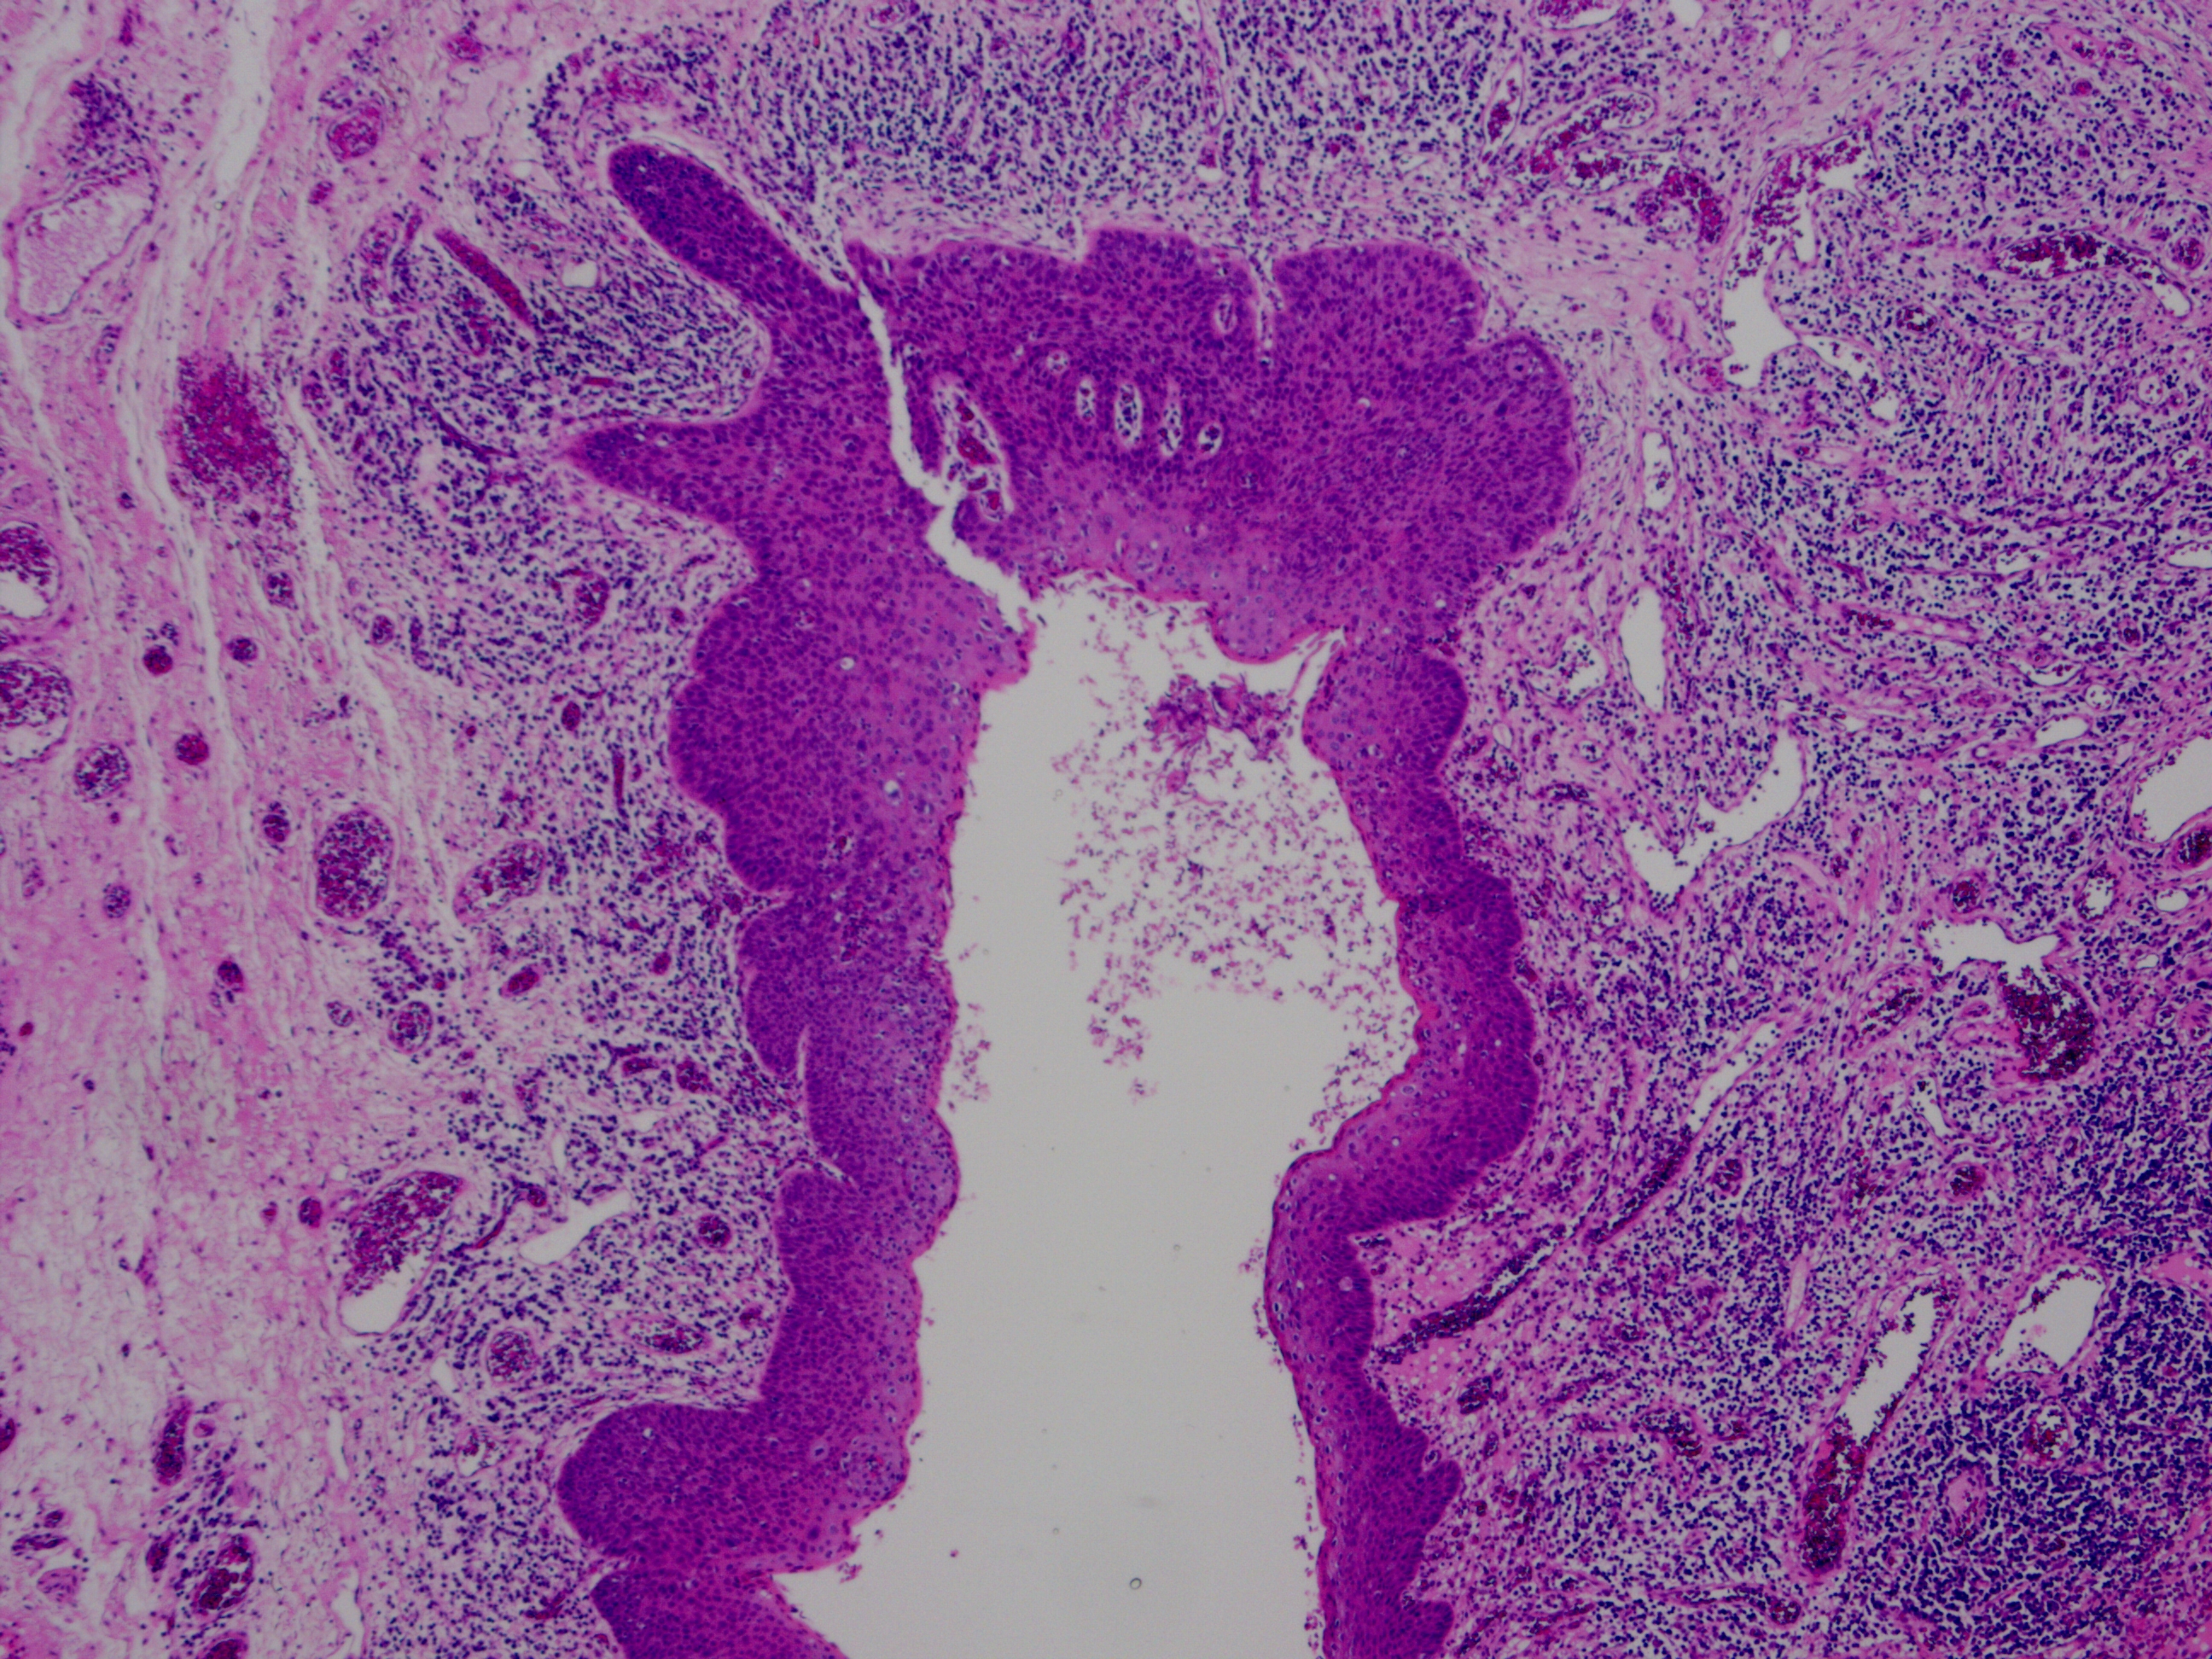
(H&E, original magnification ×40)
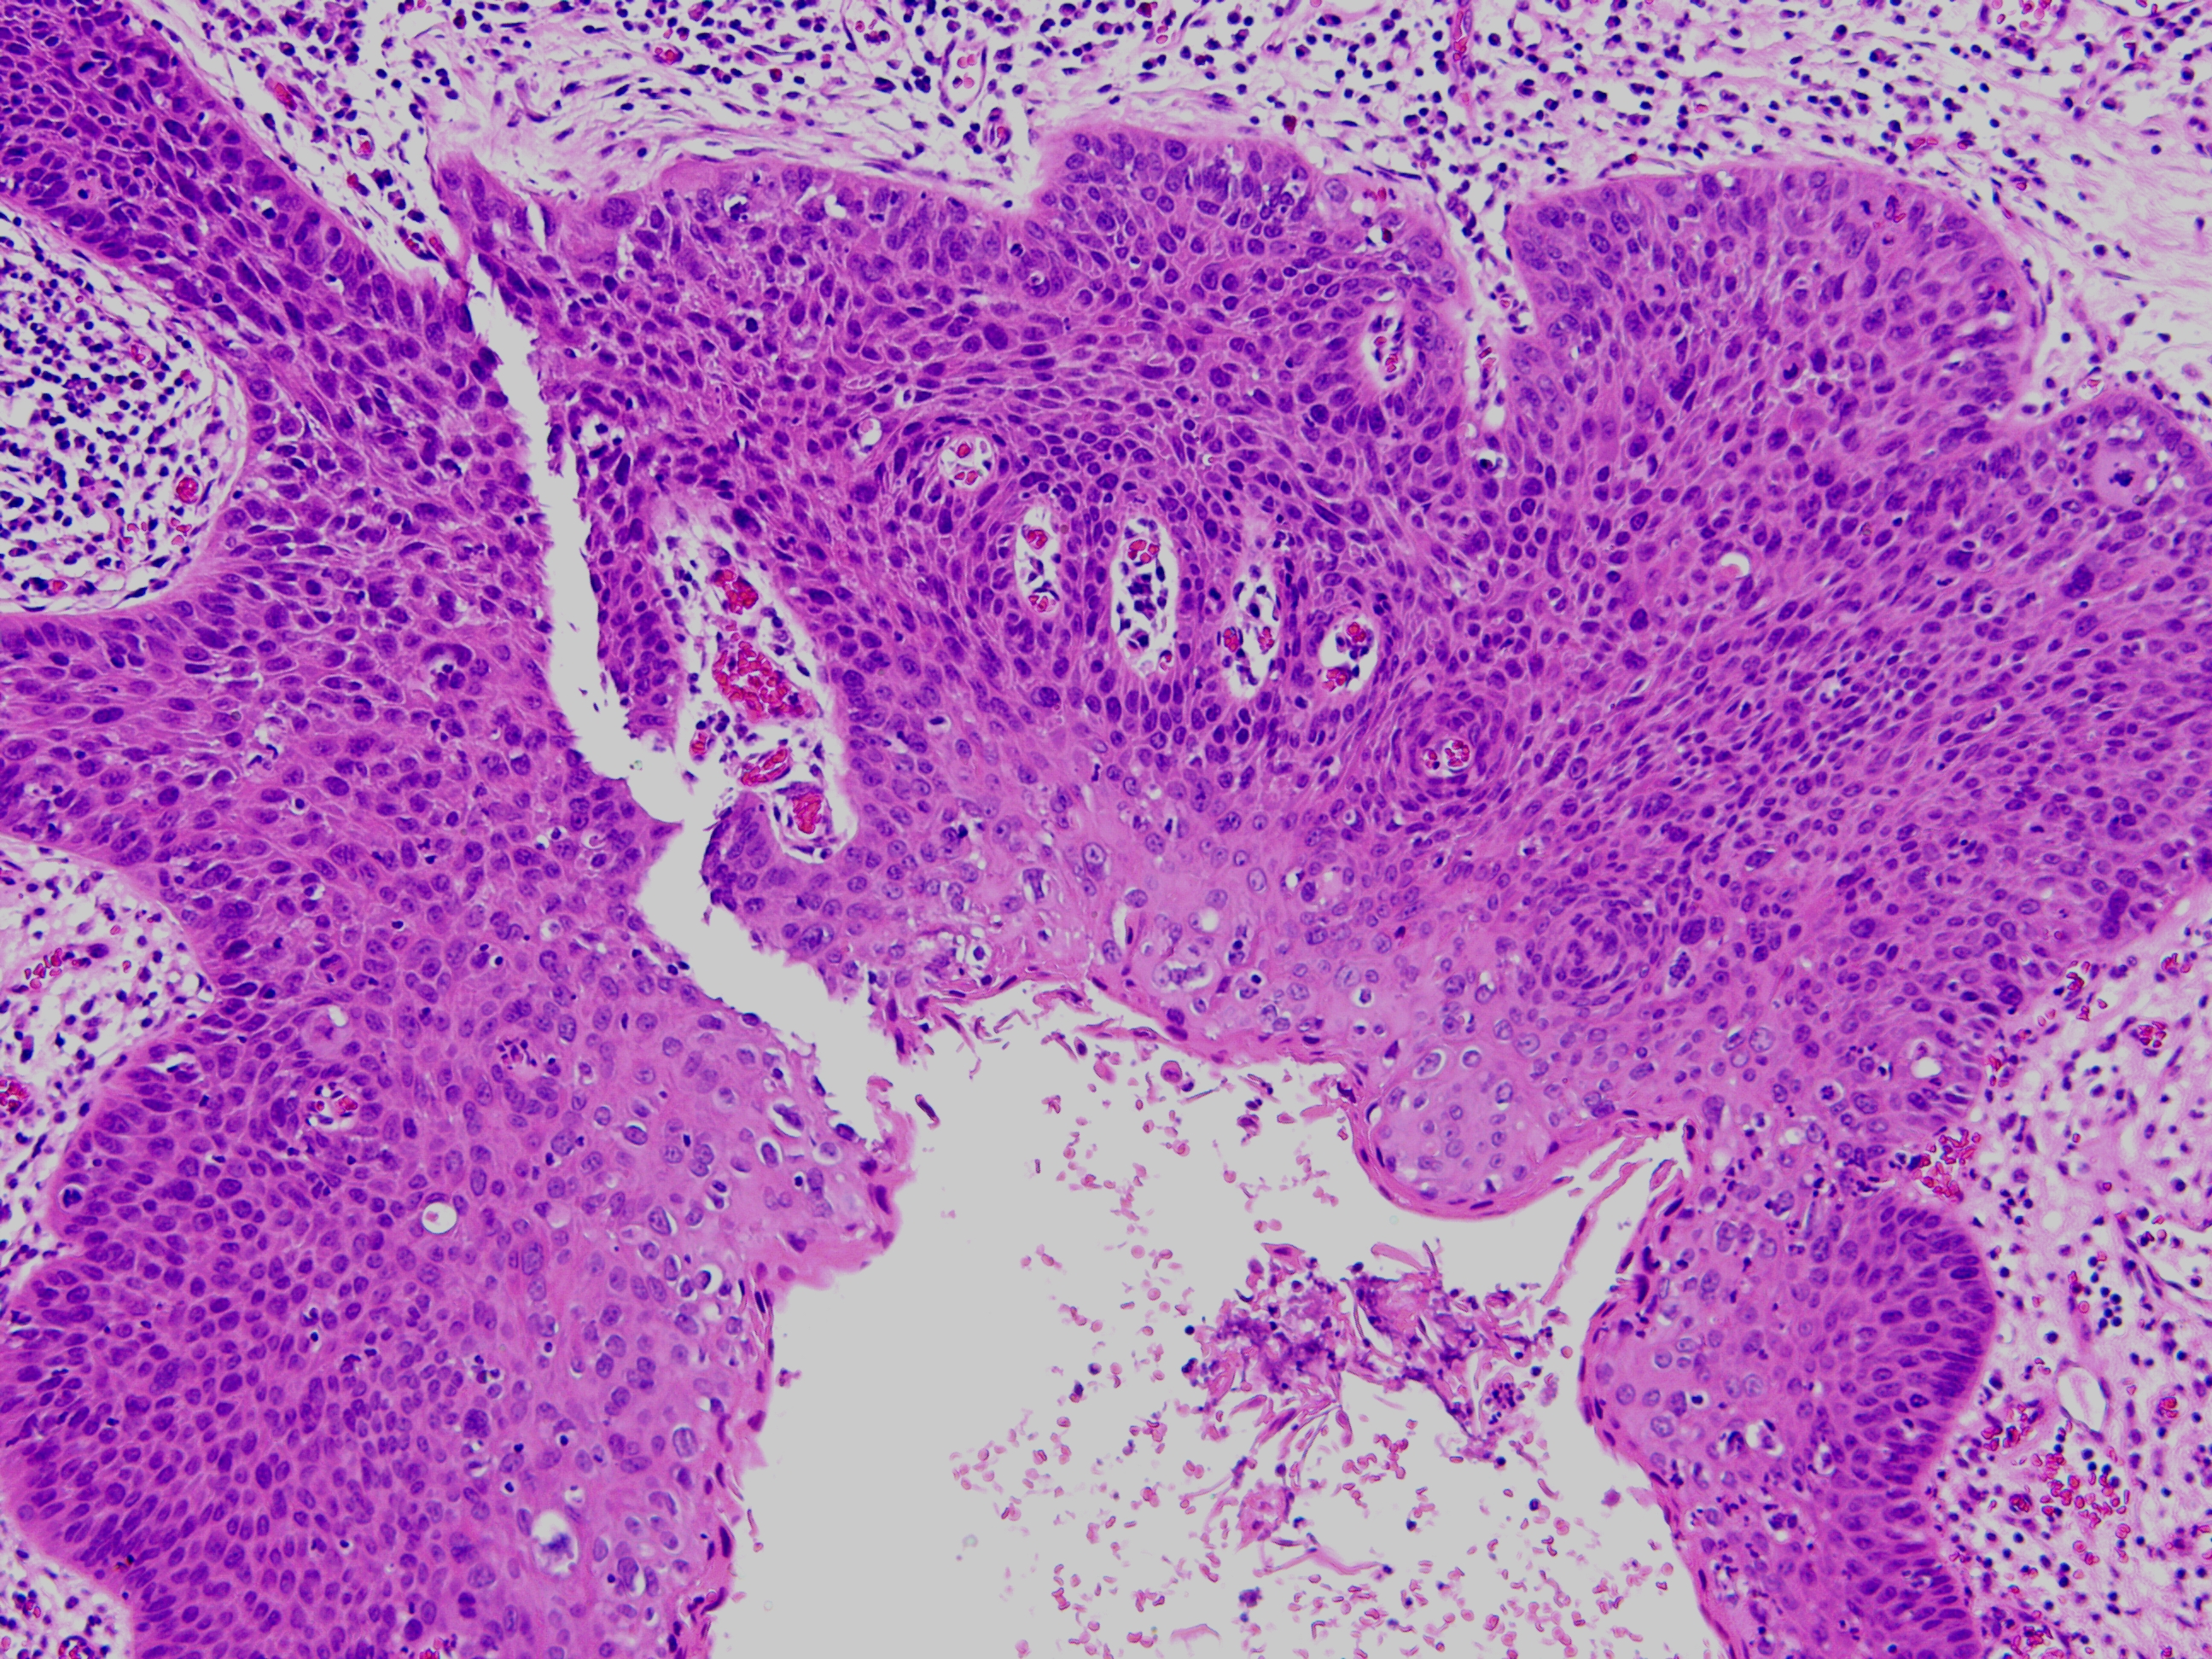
(H&E, original magnification ×100)
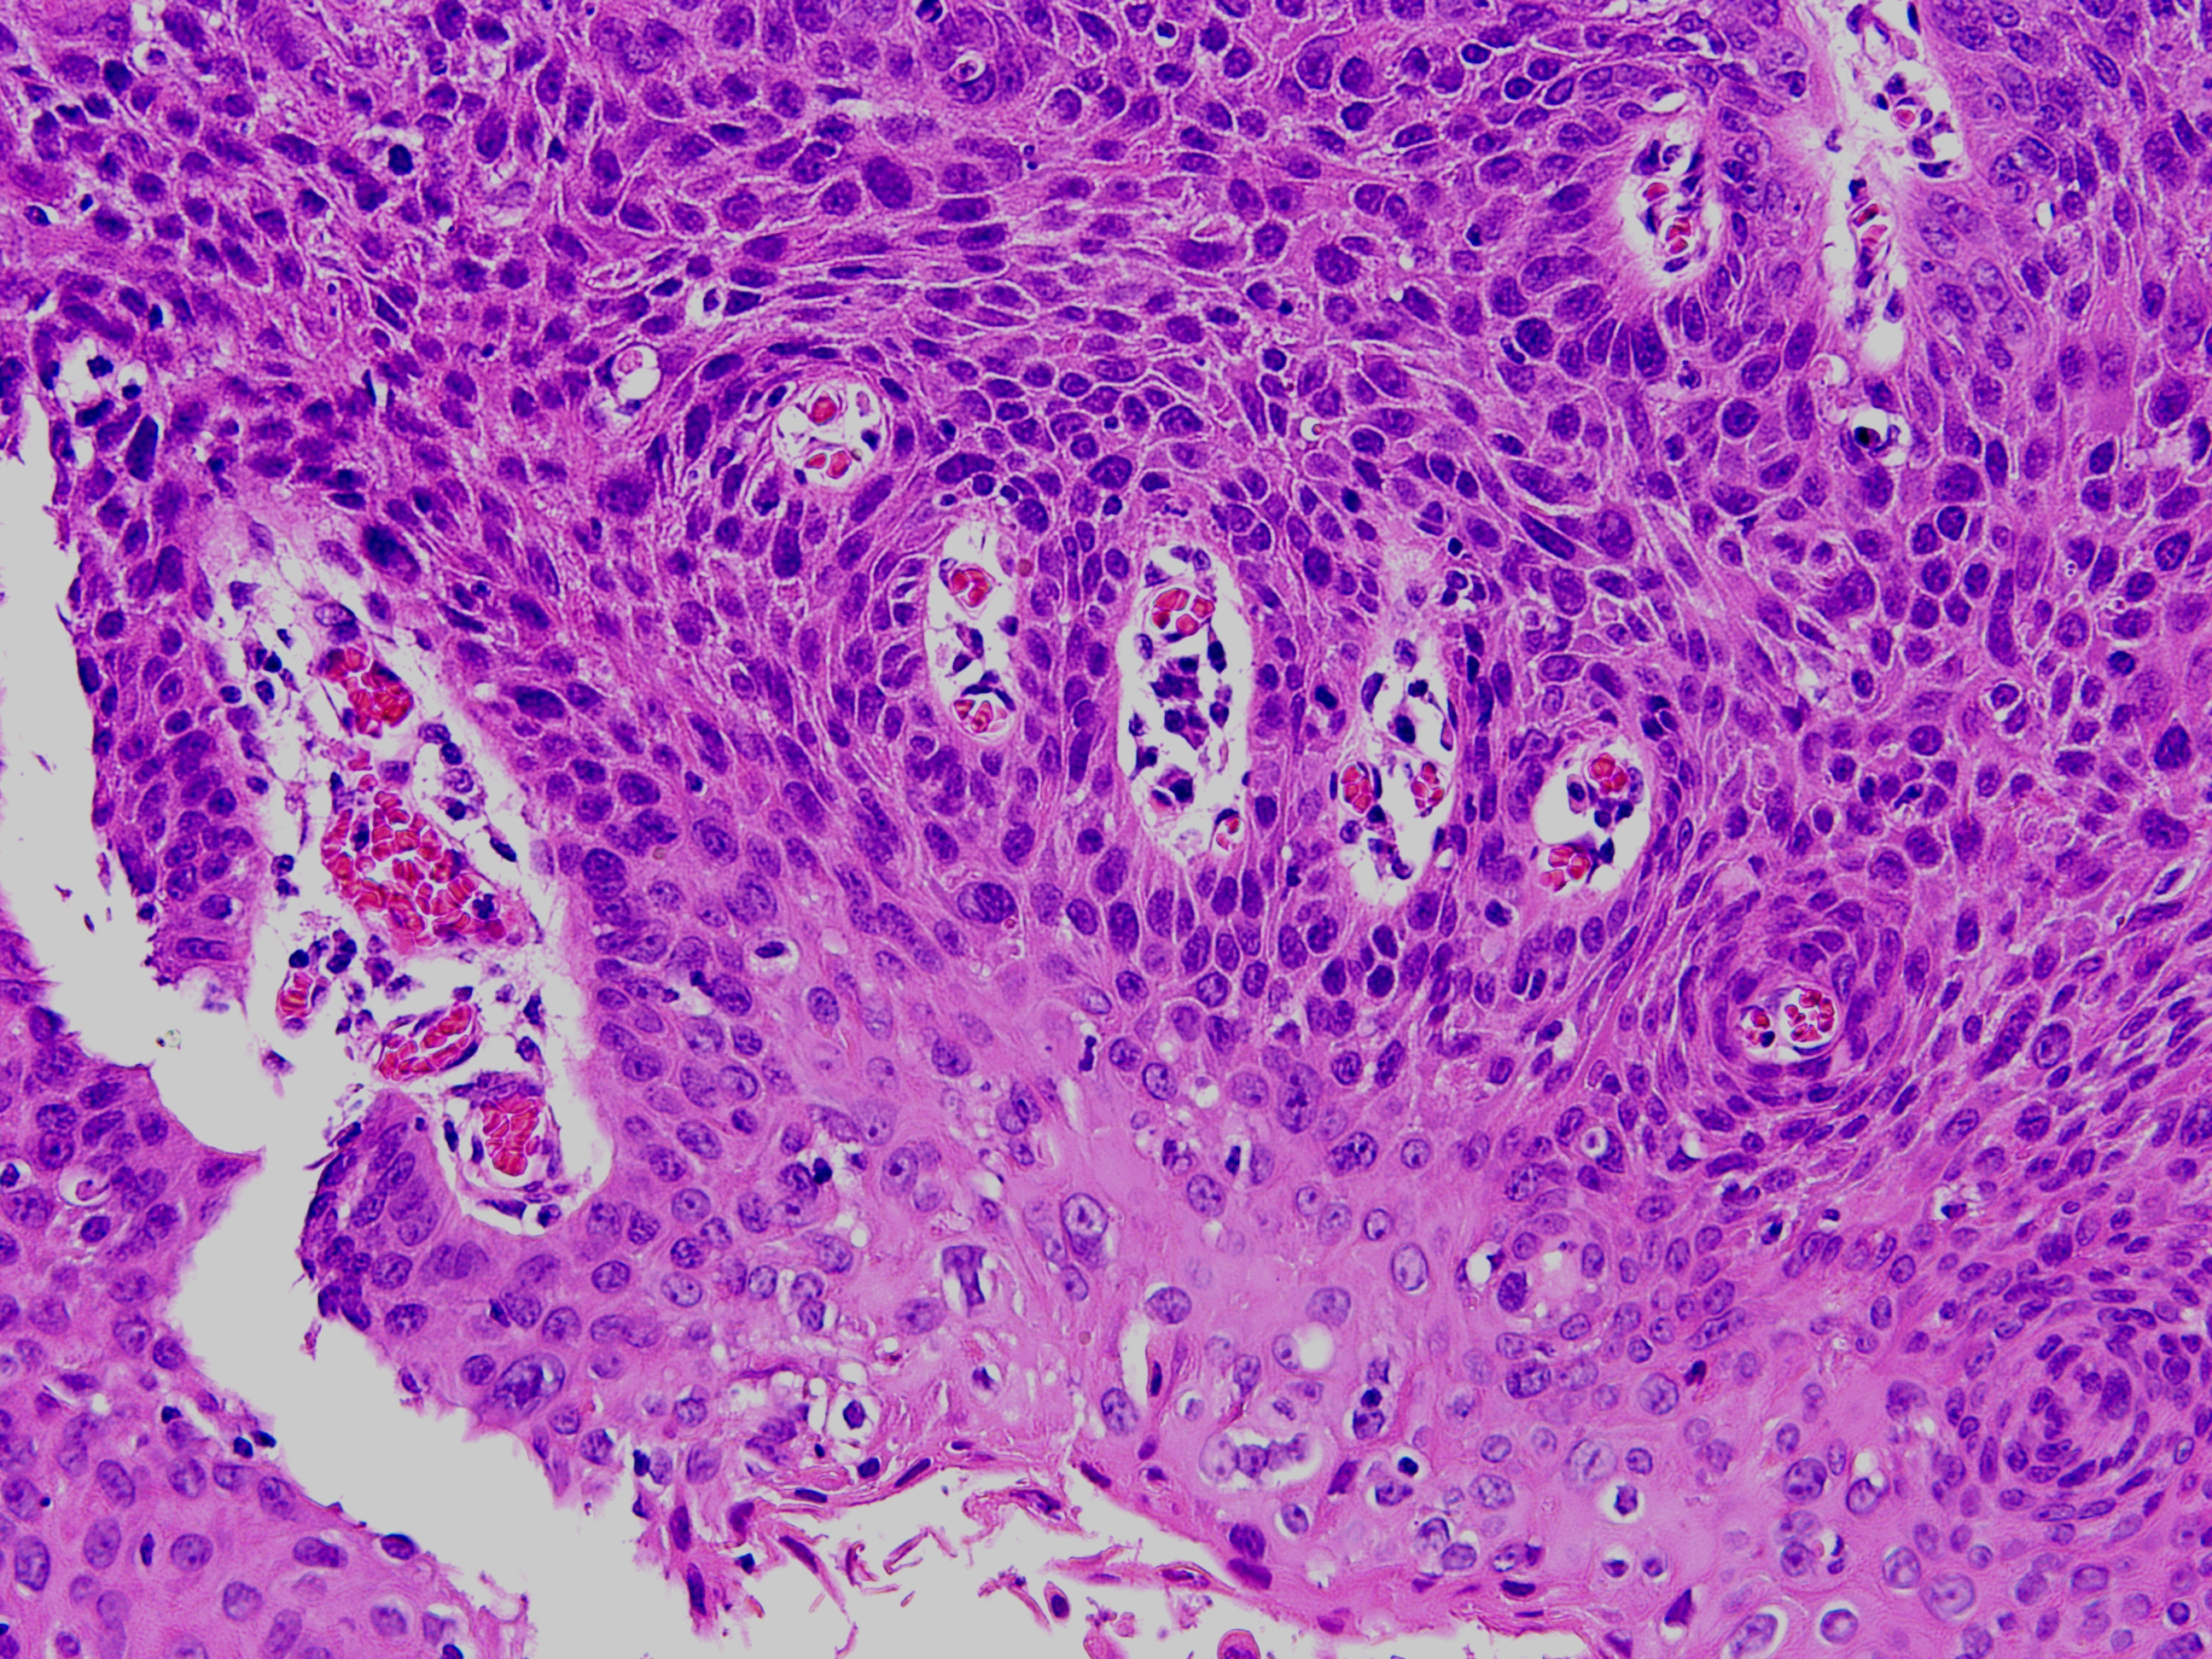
(H&E, original magnification ×200)
Histology of a lesion of the tongue (H&E). The pathologist photographed the tumor core.
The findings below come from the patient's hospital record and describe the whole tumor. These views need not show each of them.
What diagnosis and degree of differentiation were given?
Well differentiated squamous cell carcinoma (G1).
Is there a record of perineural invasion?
No.
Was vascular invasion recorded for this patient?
No, none was recorded.
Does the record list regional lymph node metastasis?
No.
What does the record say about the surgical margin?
Negative.